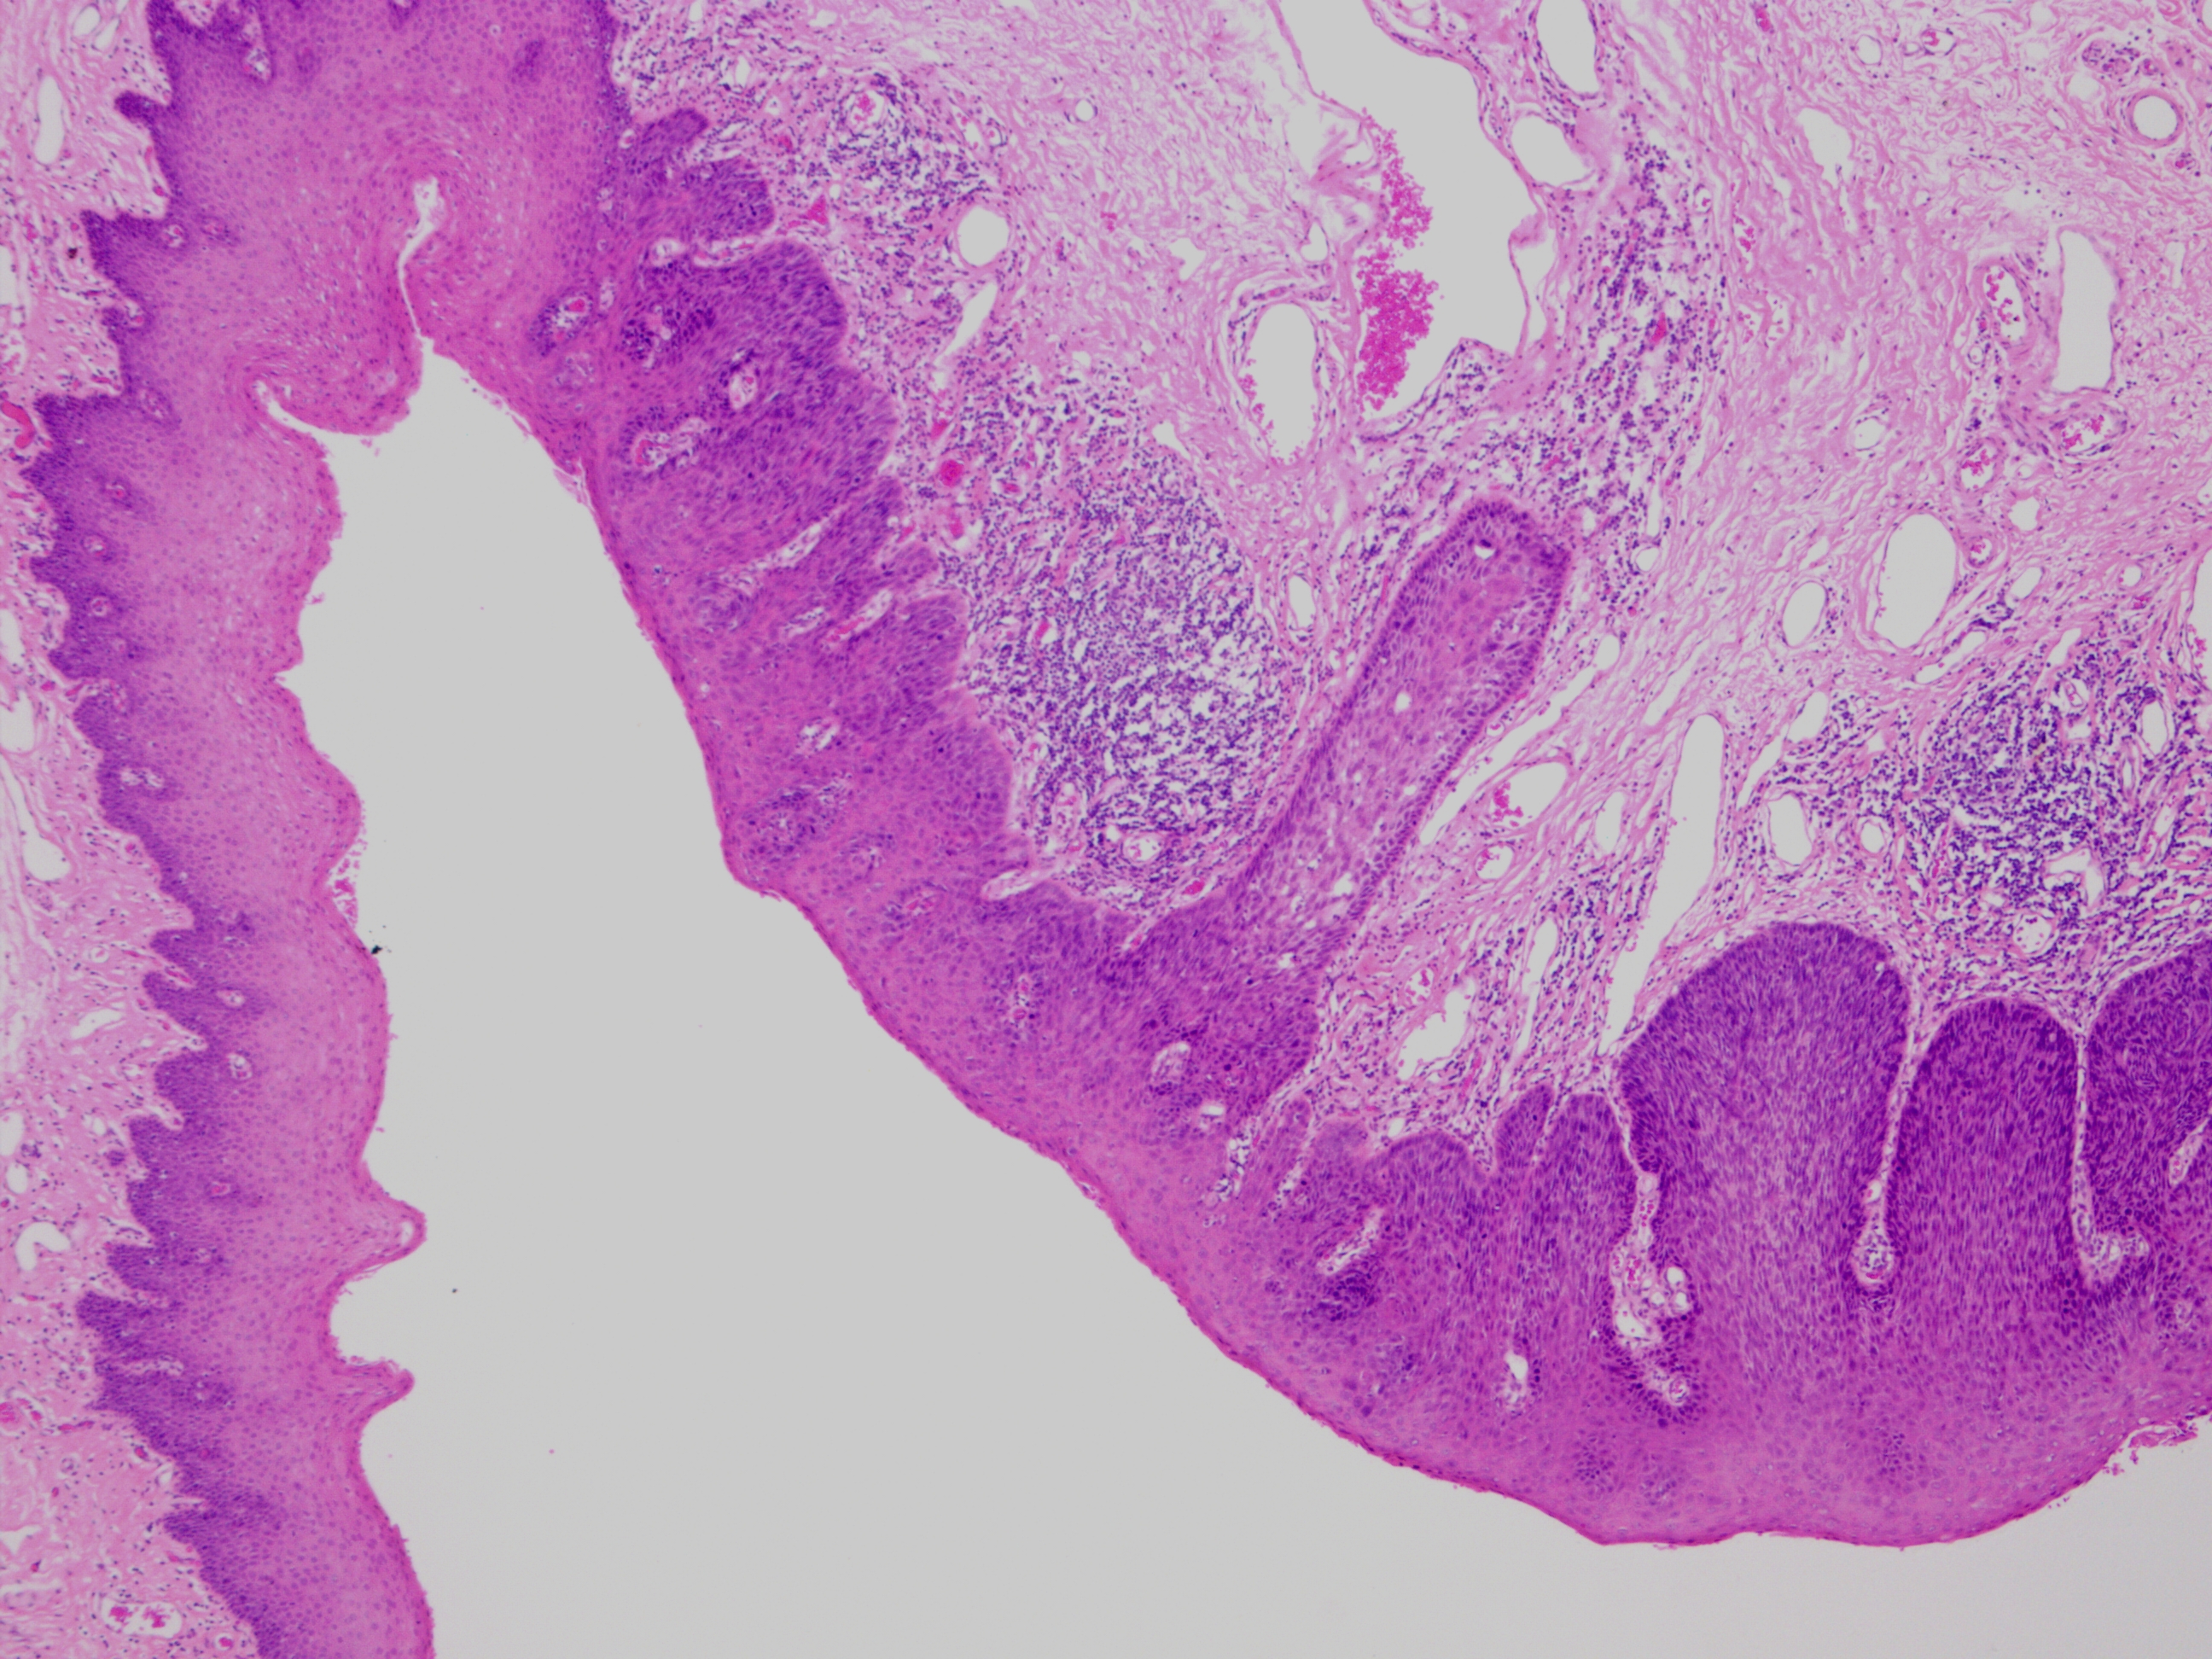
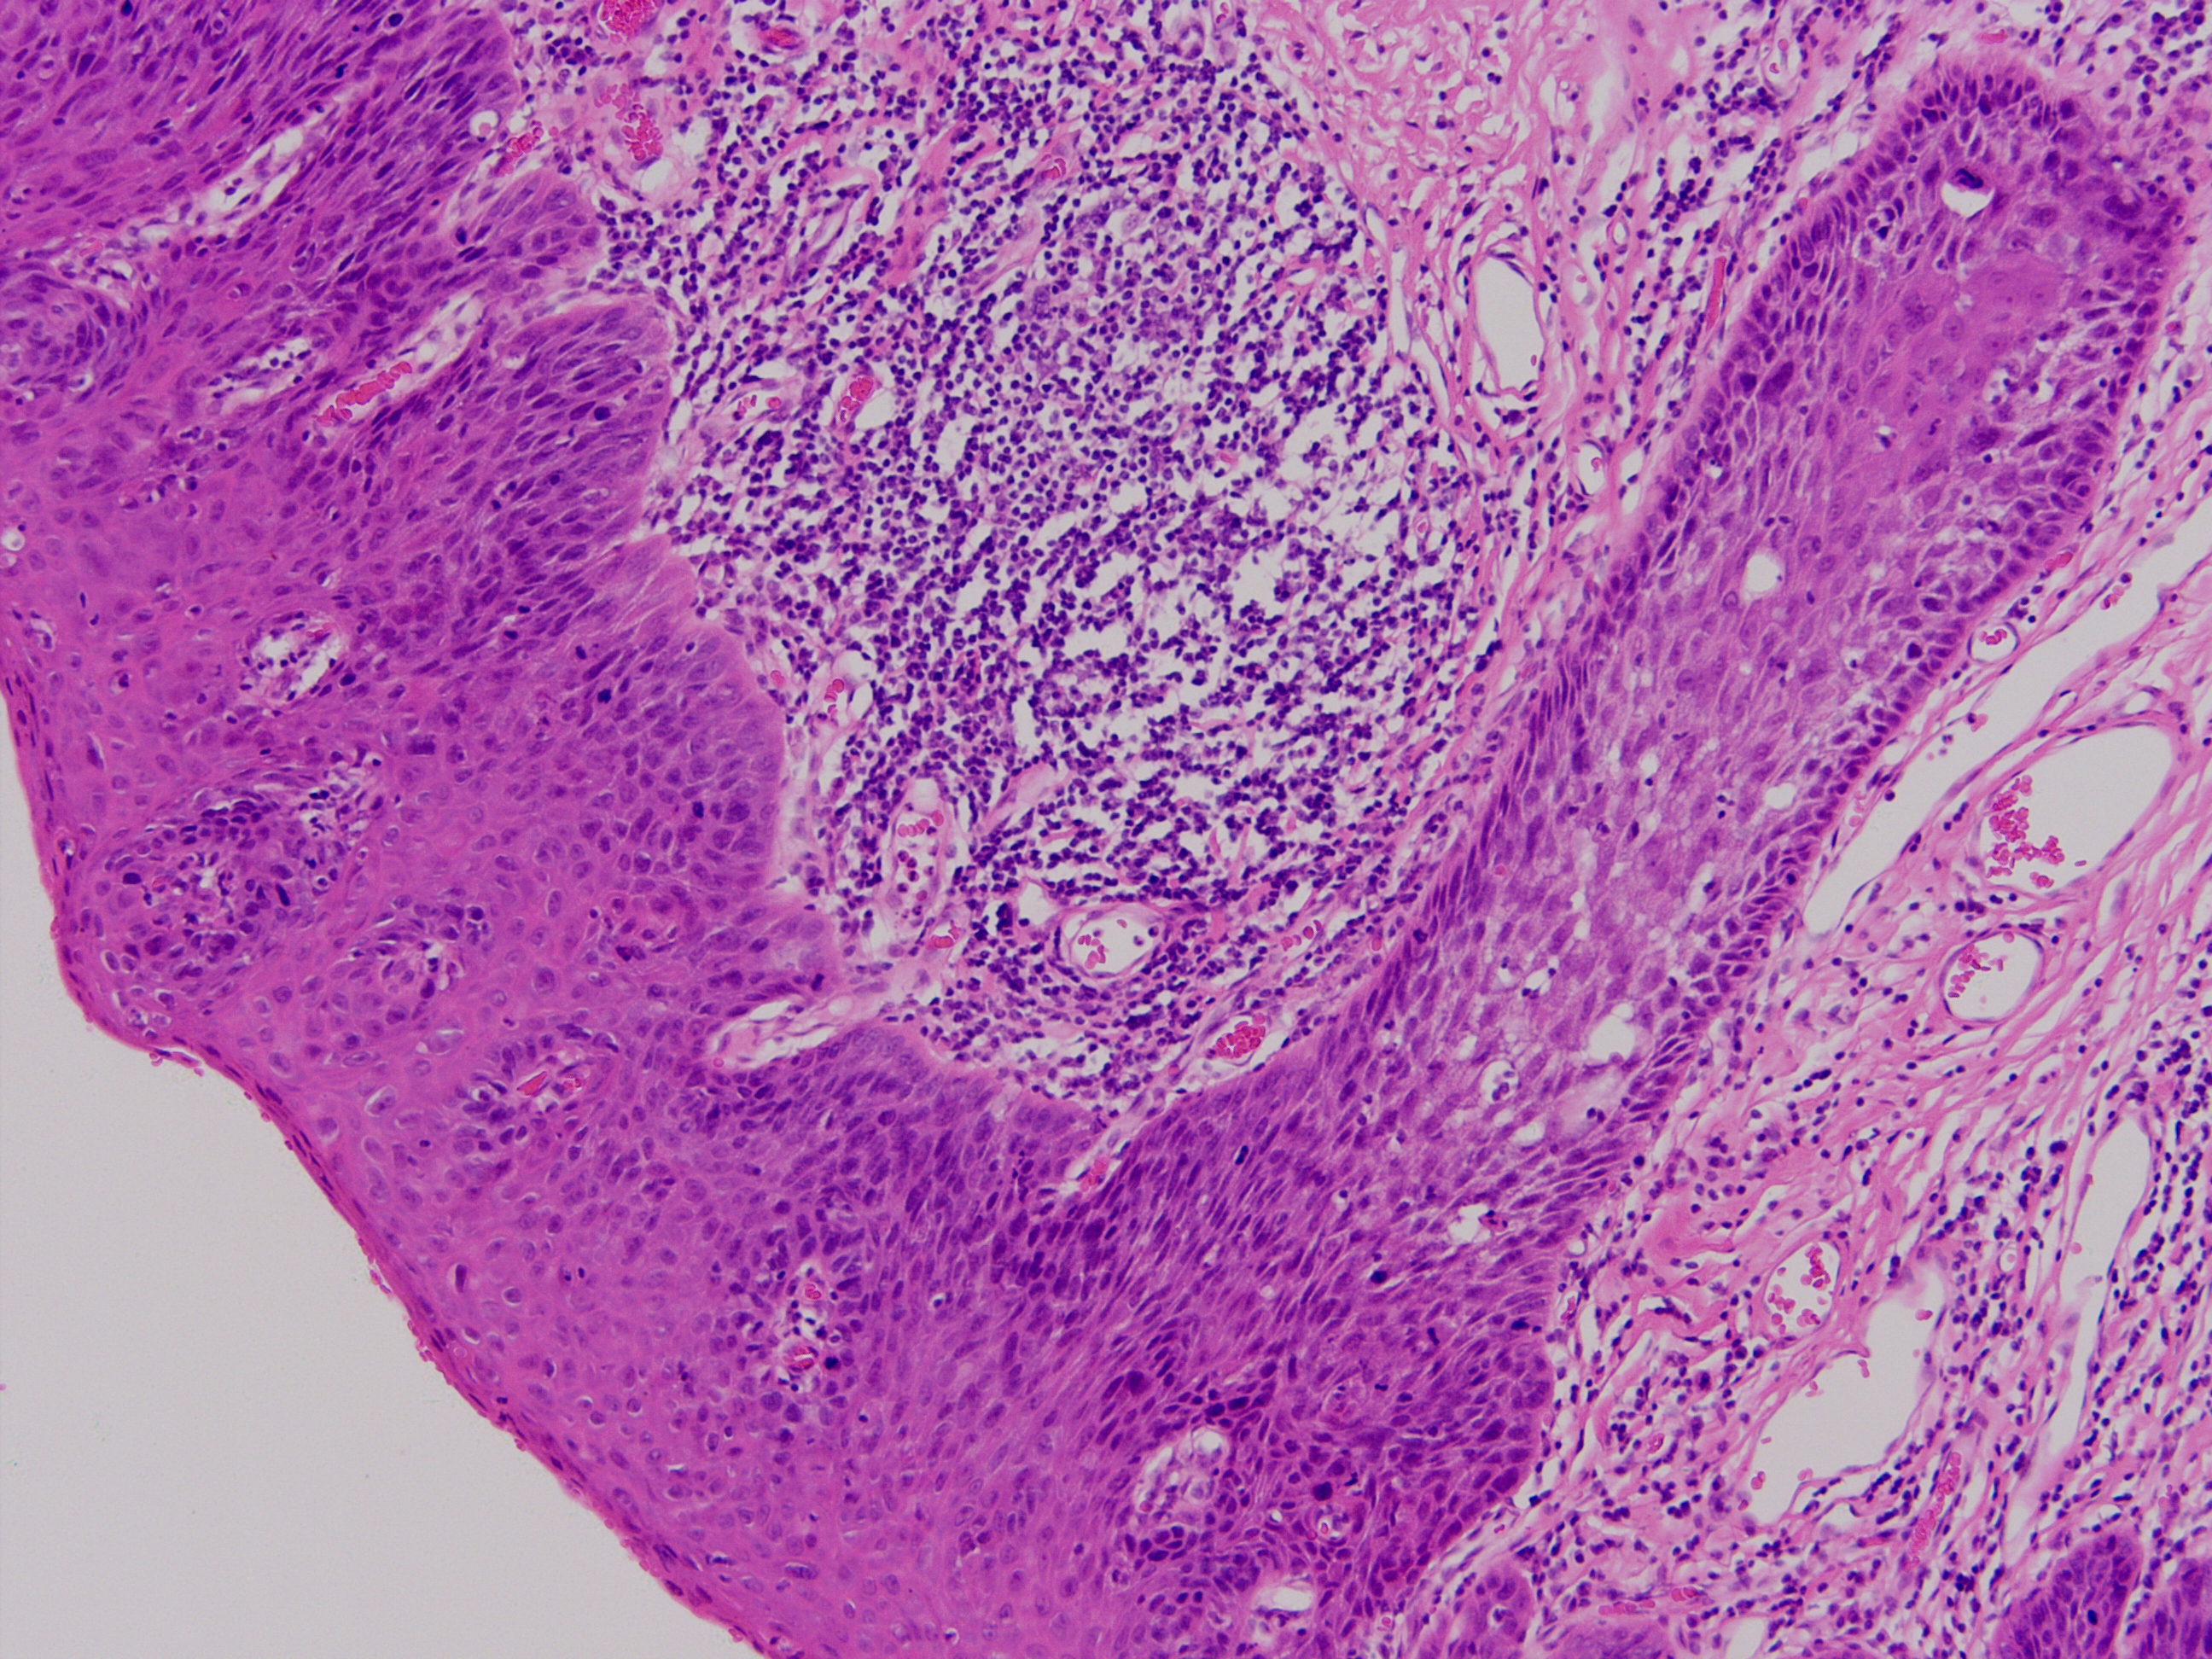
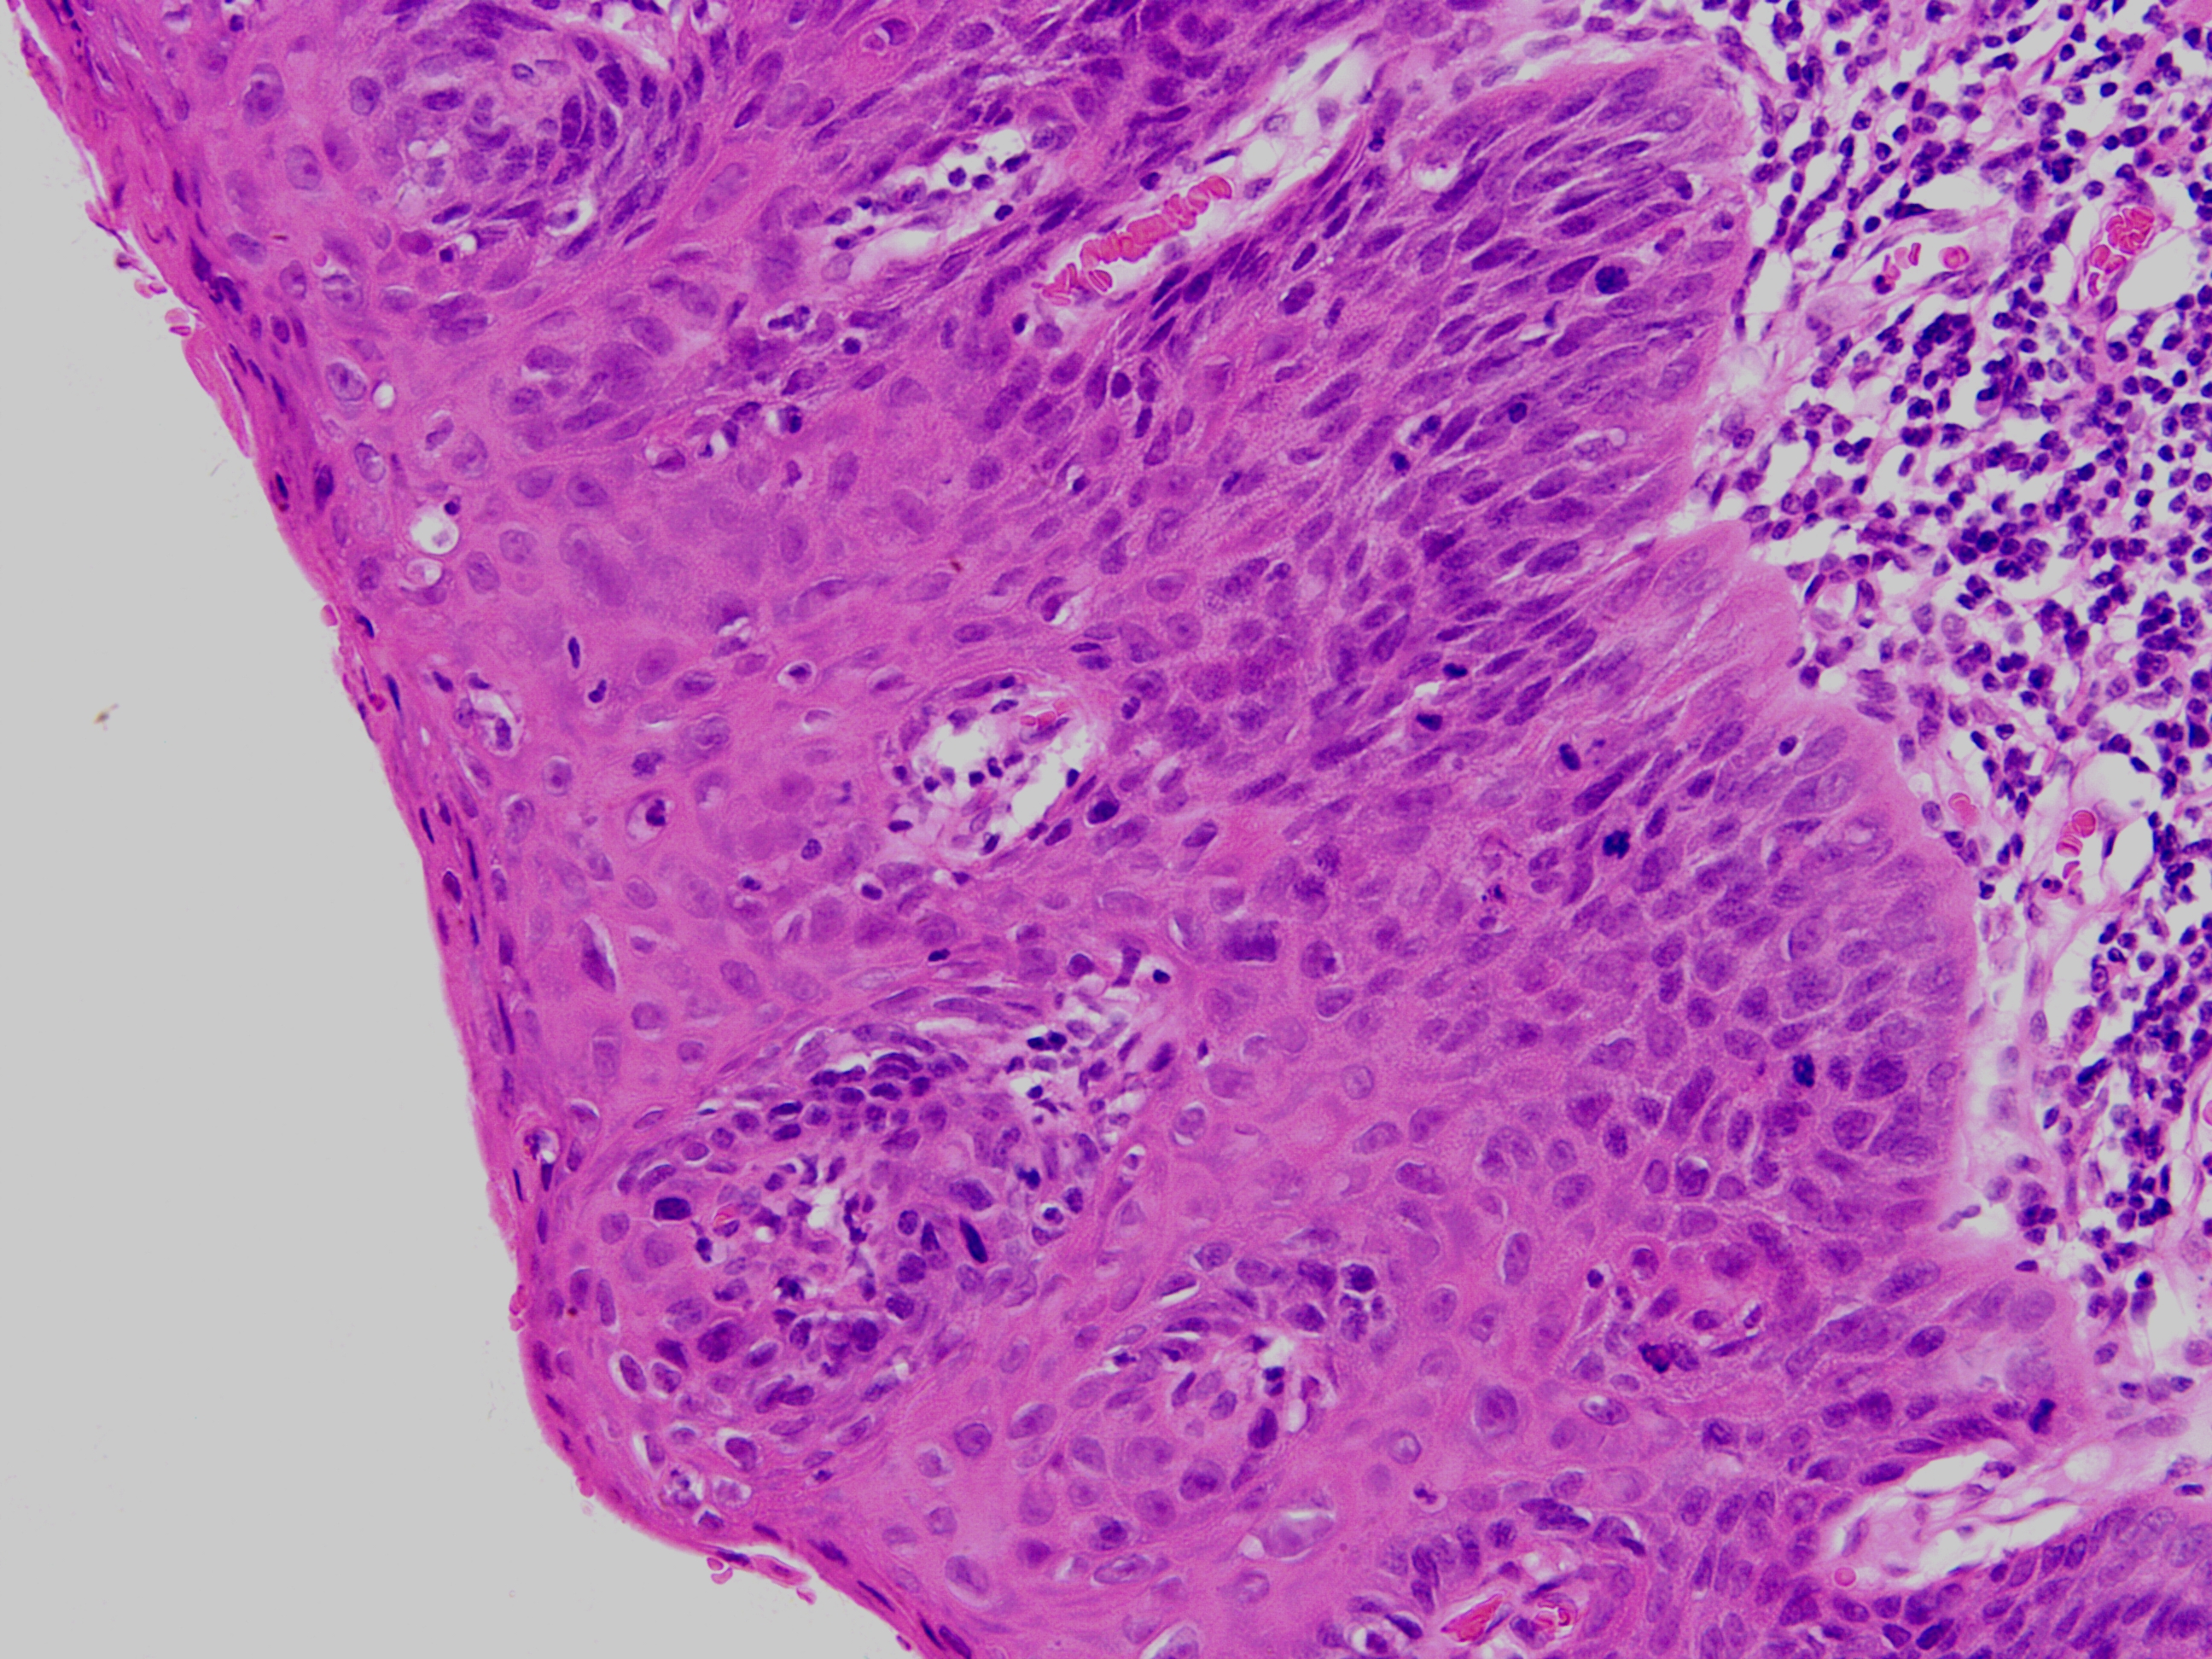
Hematoxylin and eosin section from the tongue, with the tumor photographed through the microscope at total magnifications of 40×, 100× and 200×, in that order.
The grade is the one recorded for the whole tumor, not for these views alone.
The patient's tumor was reported as squamous cell carcinoma (SCC), well differentiated.